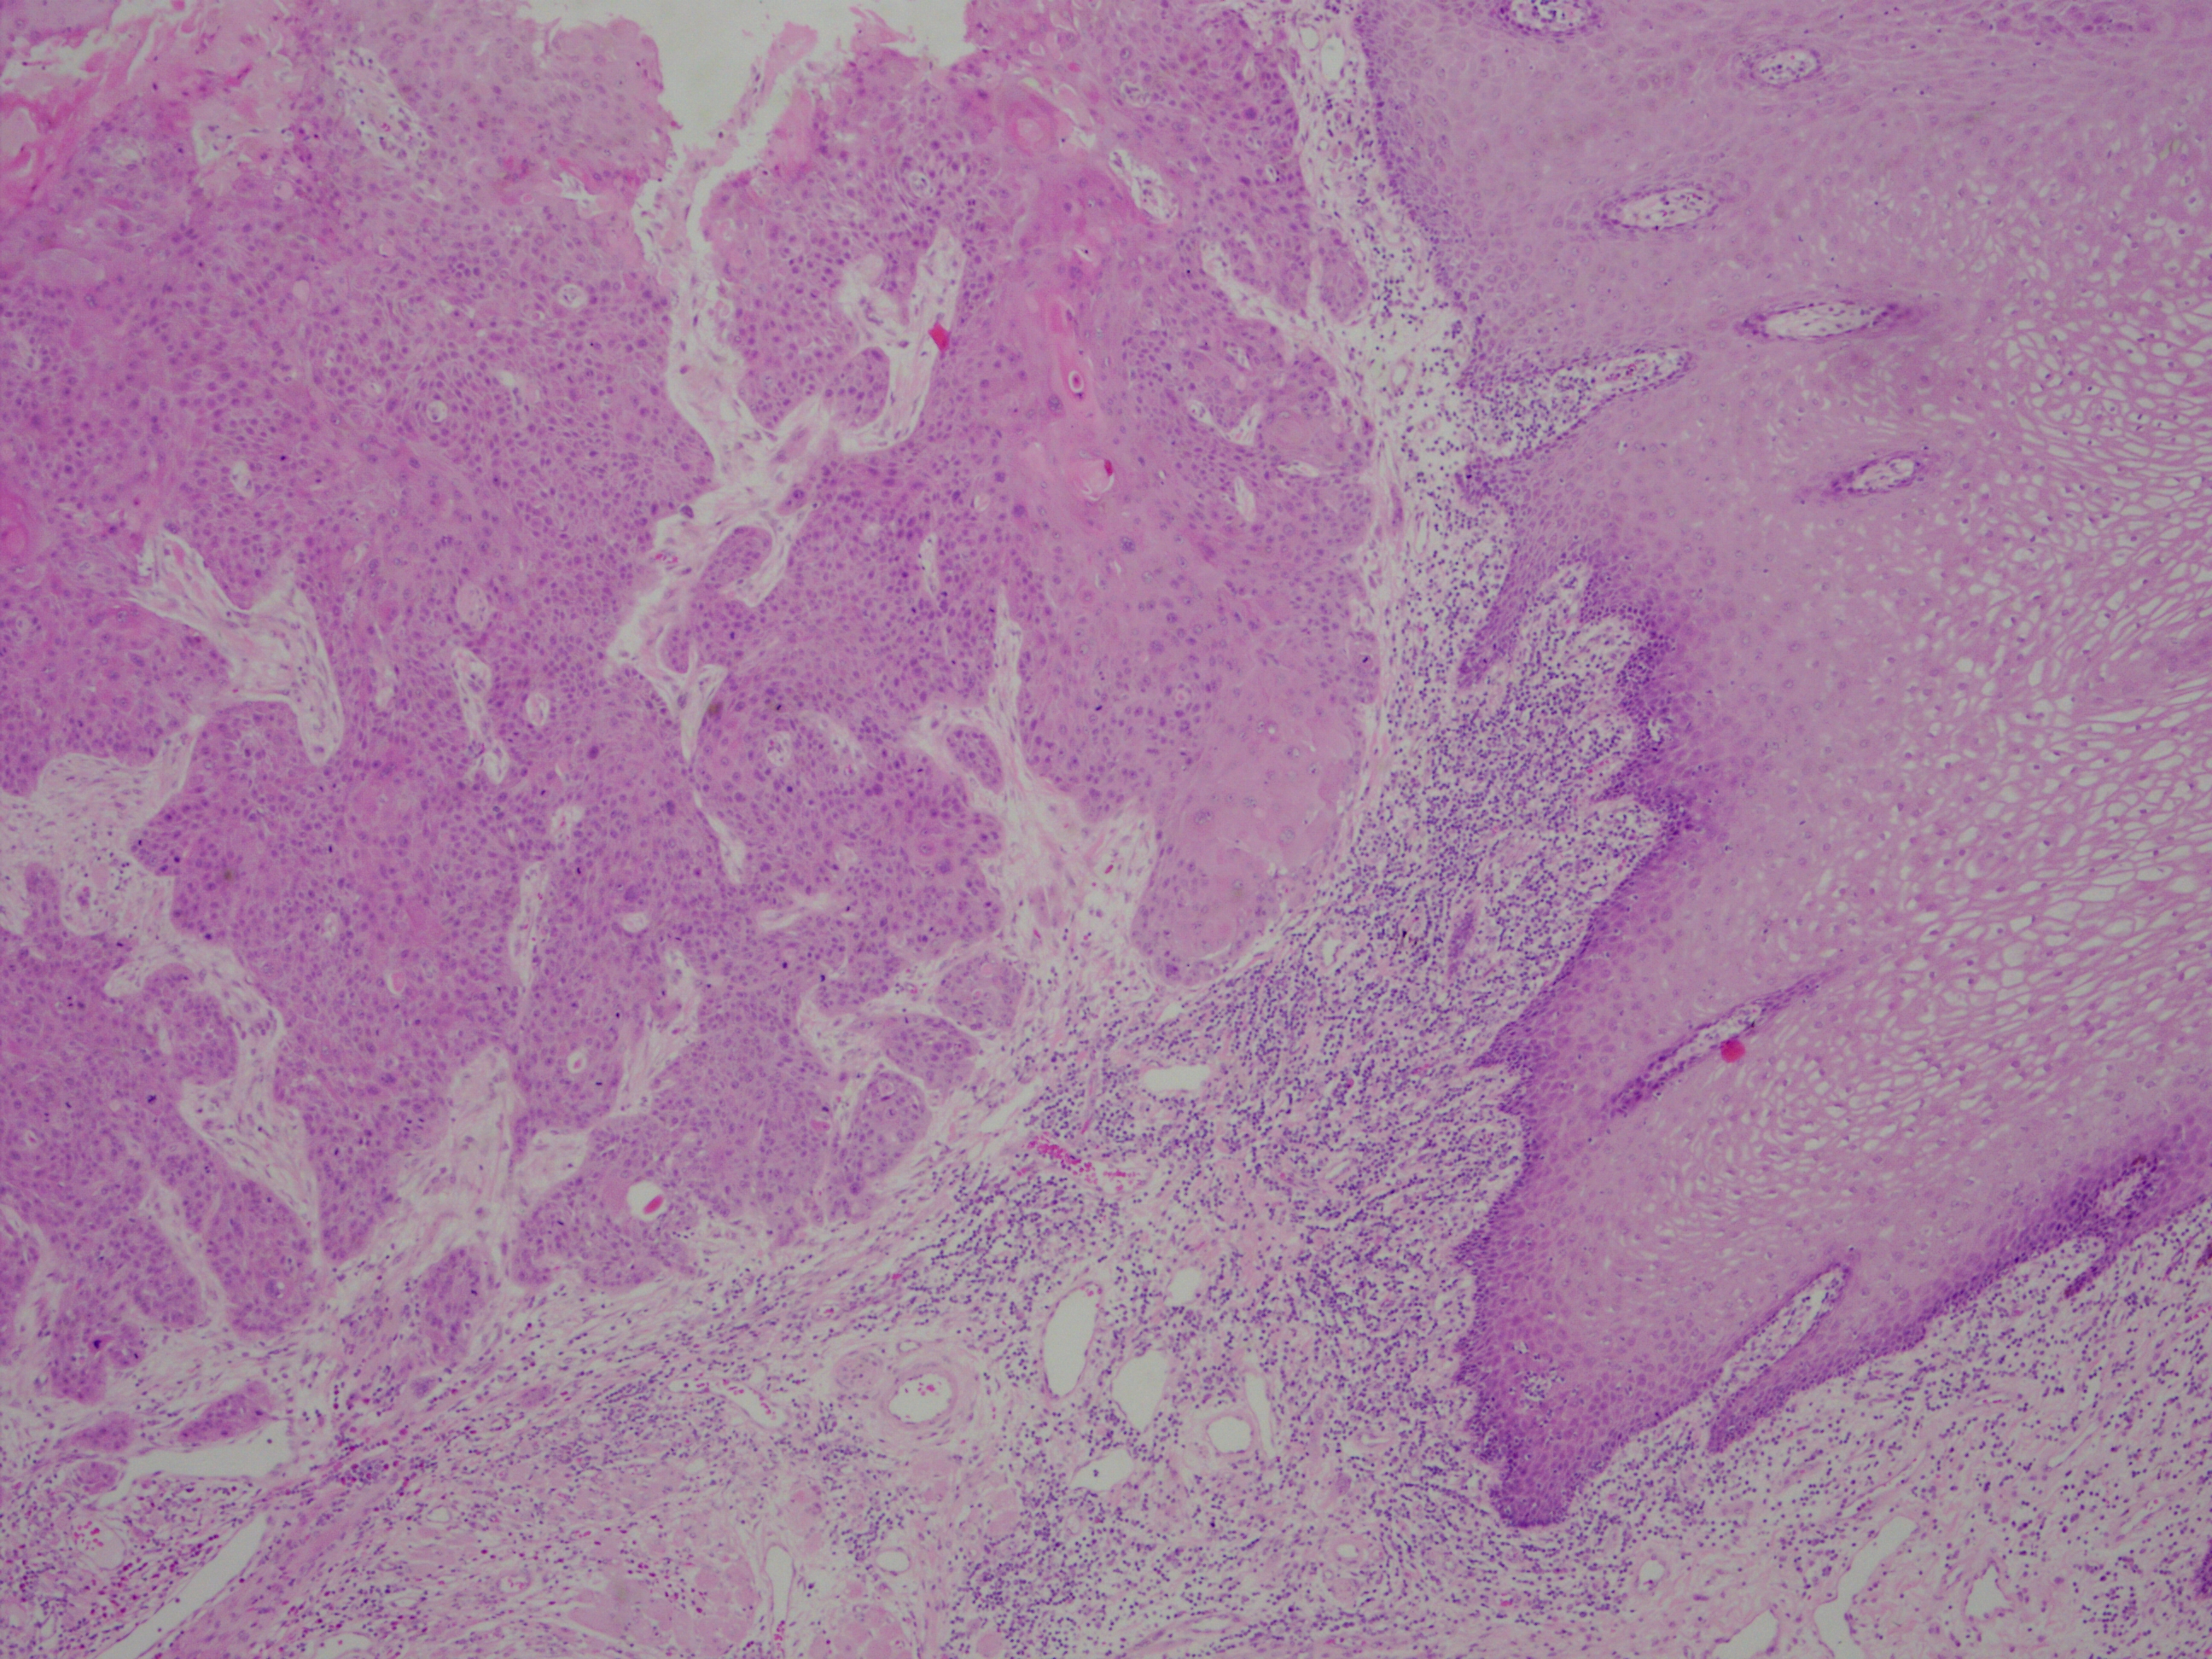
View 1: 4x objective.
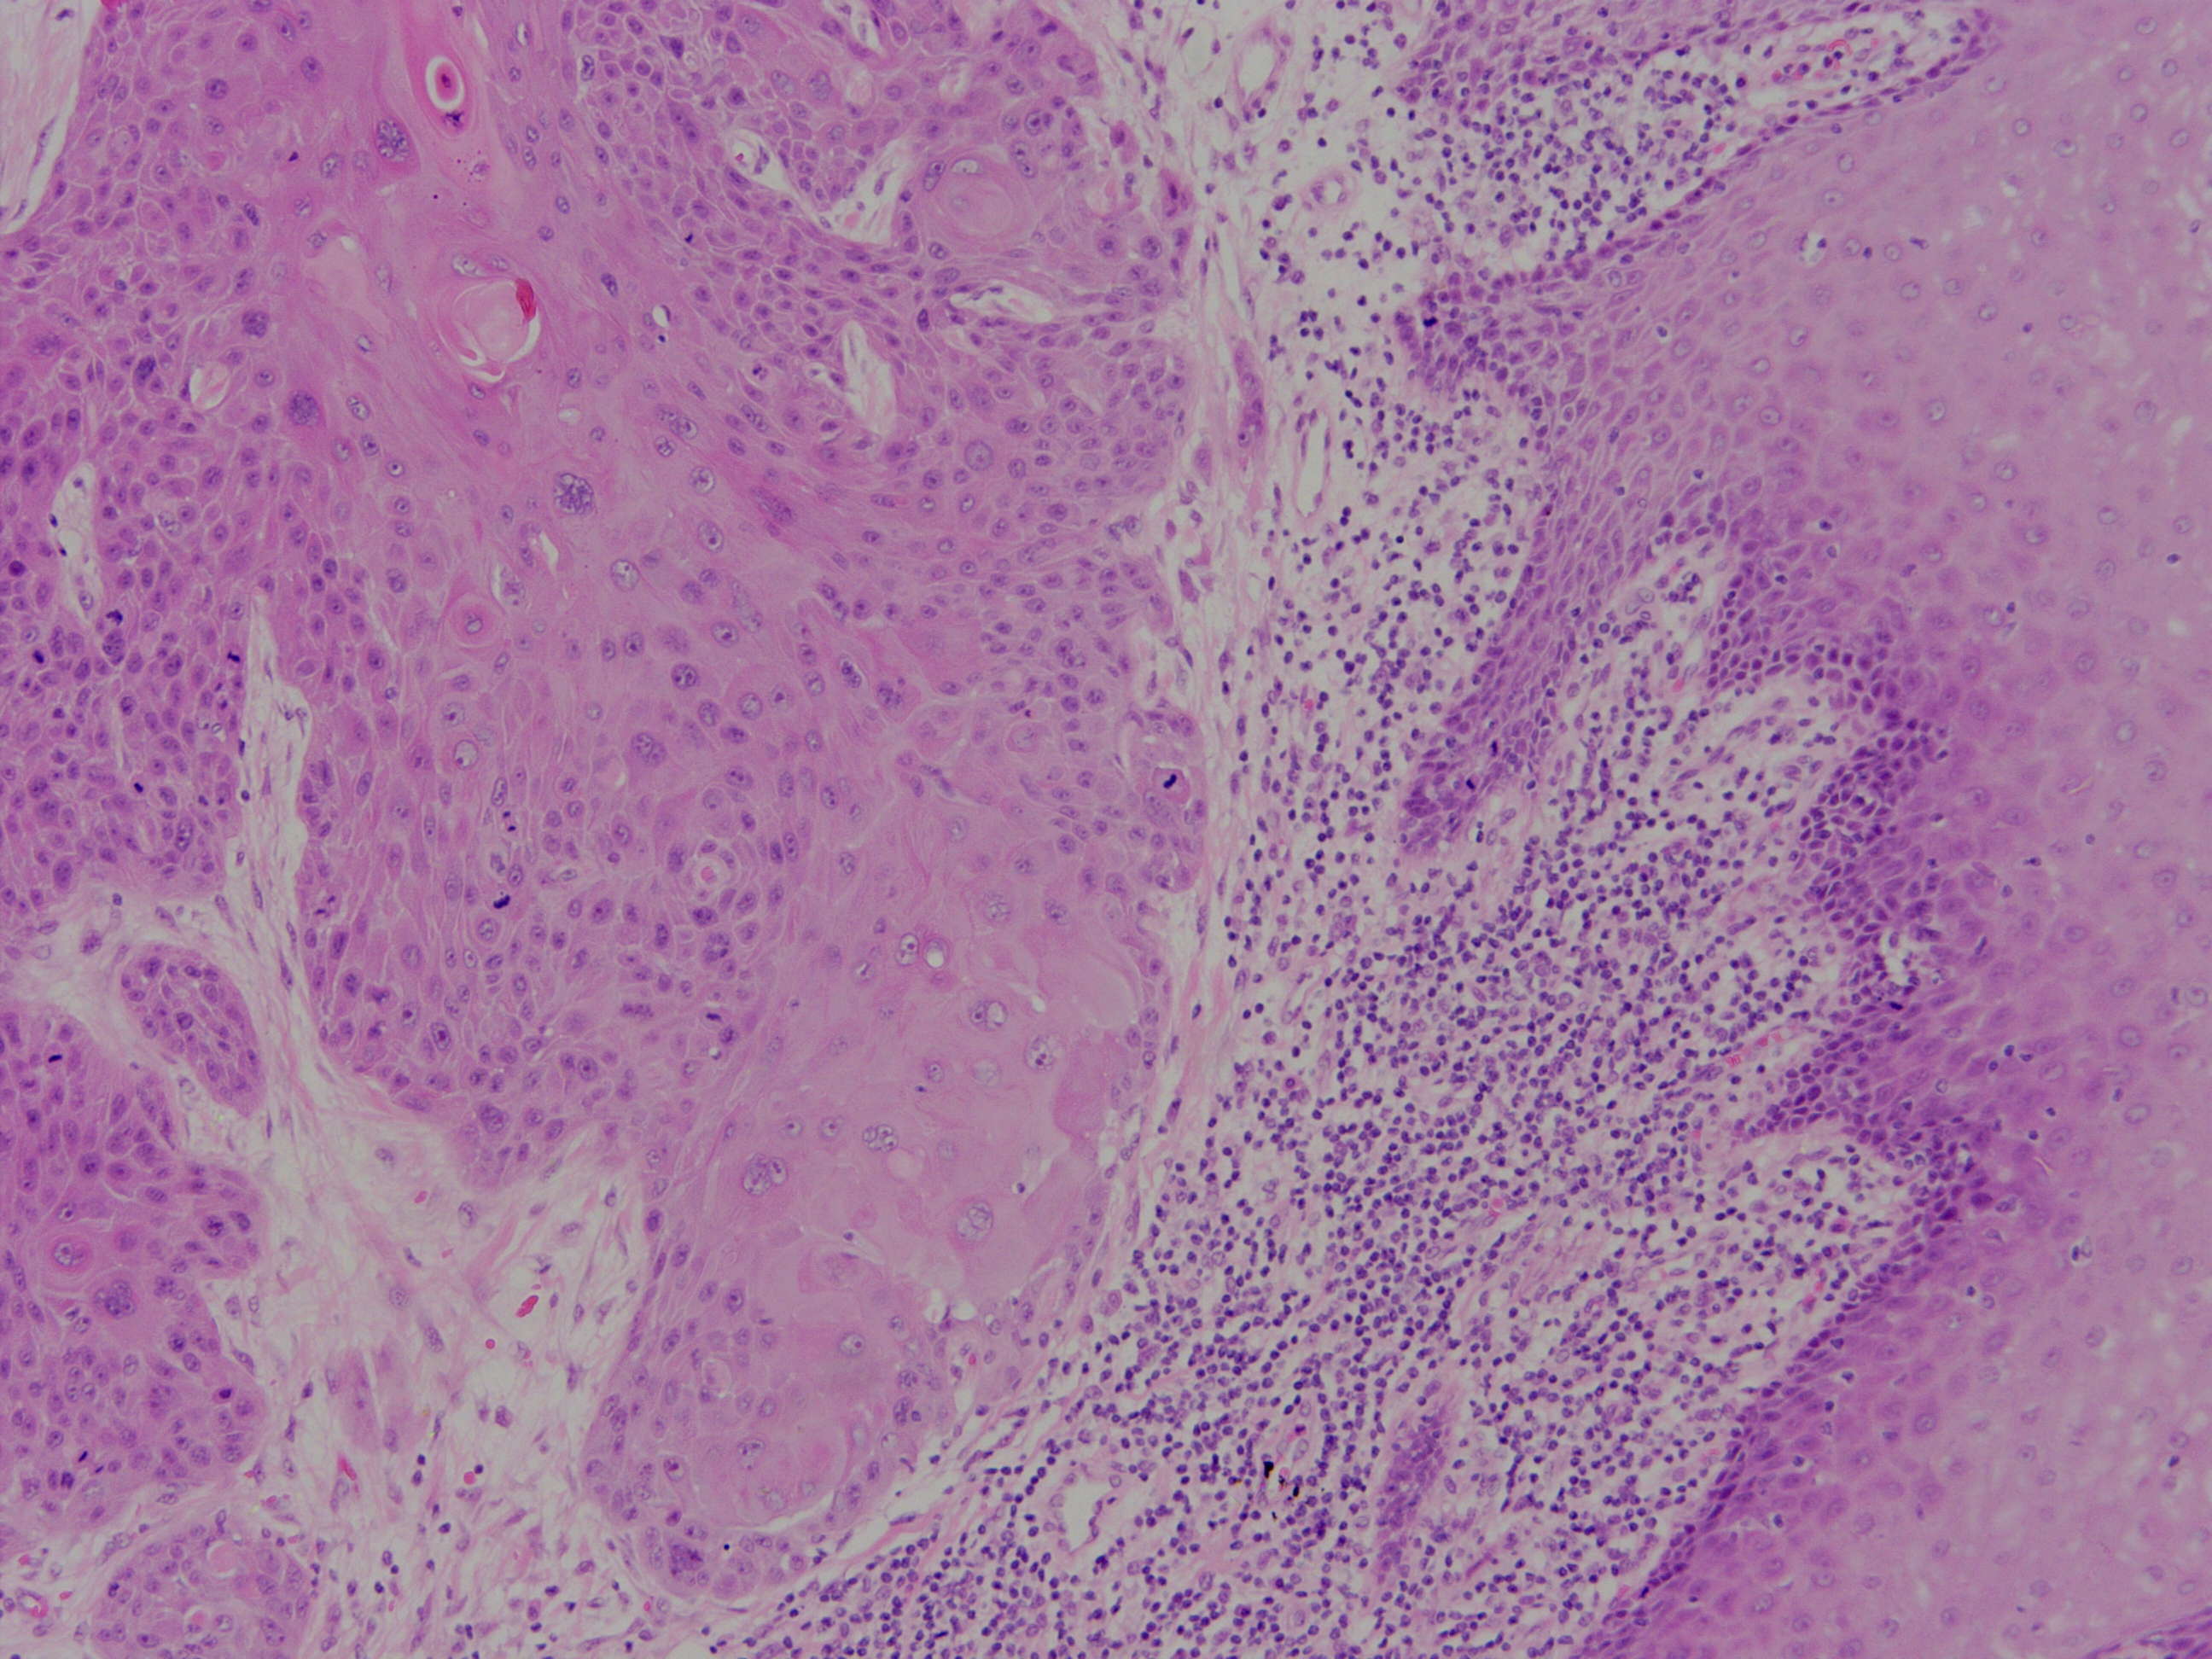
View 2: 10x objective.
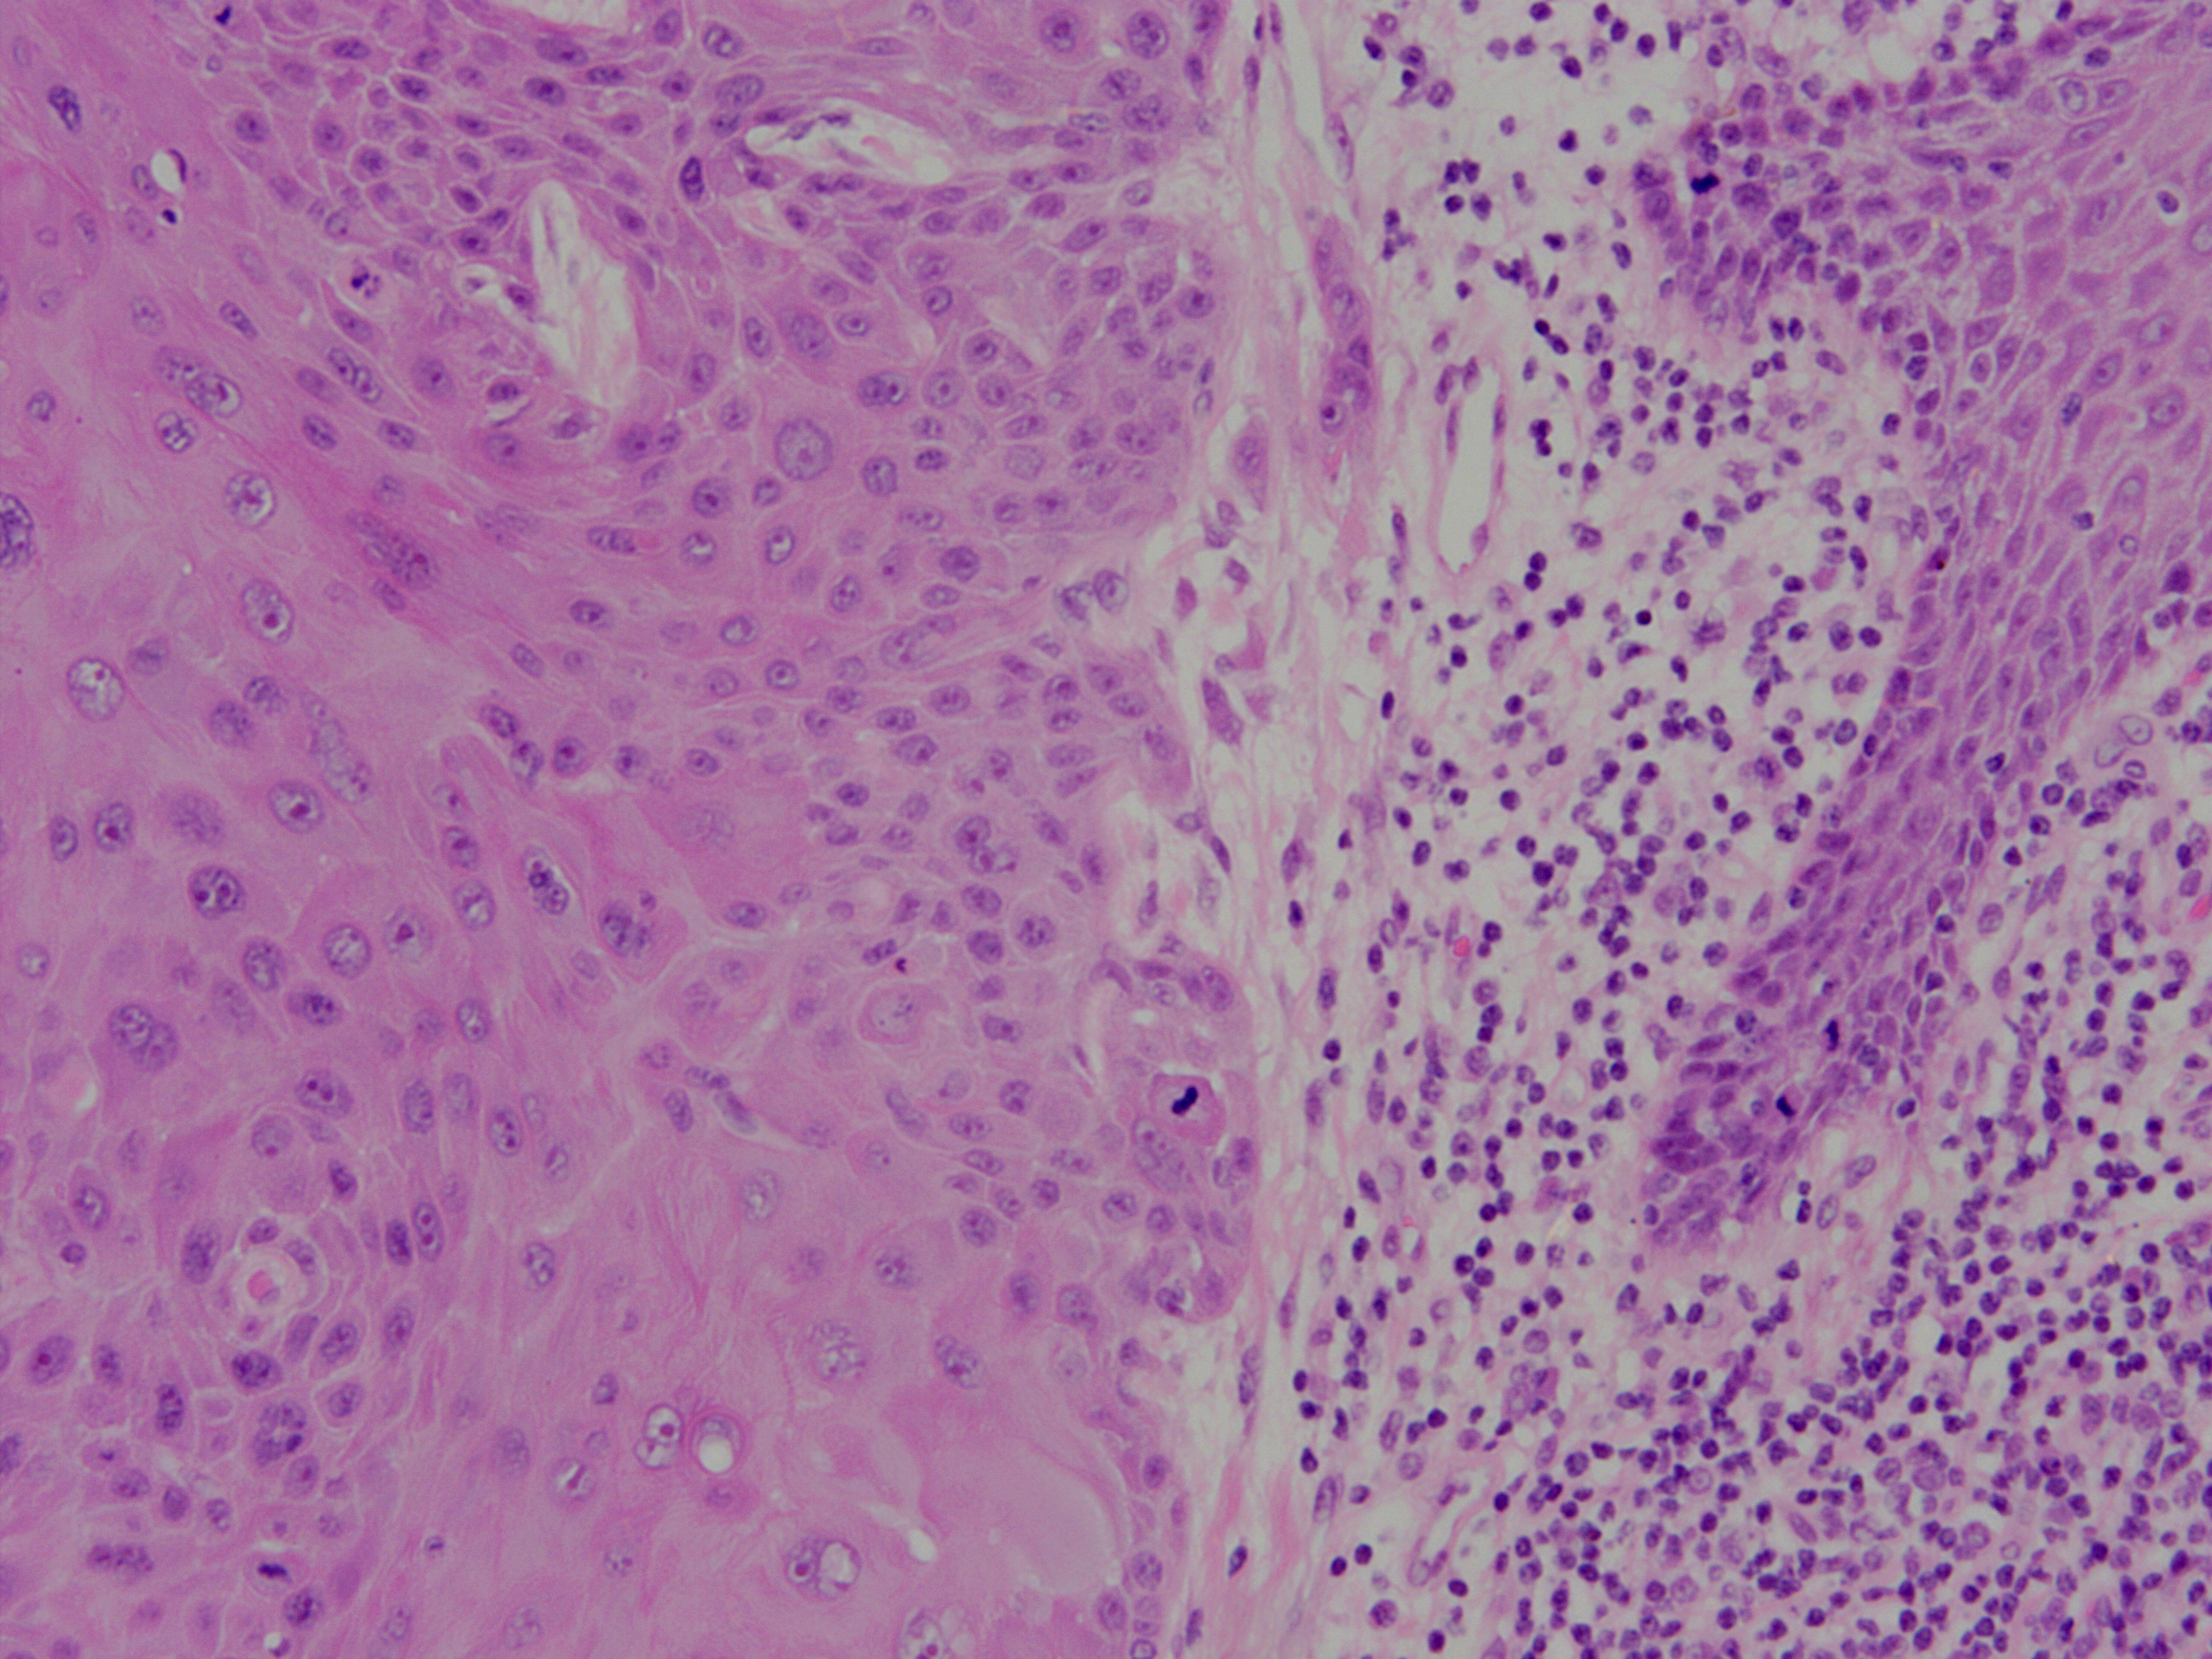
View 3: 20x objective.
H&E section from the tongue showing the tumor.
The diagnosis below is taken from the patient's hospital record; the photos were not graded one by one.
Diagnosis: oral squamous cell carcinoma
Histologic grade: moderately differentiated